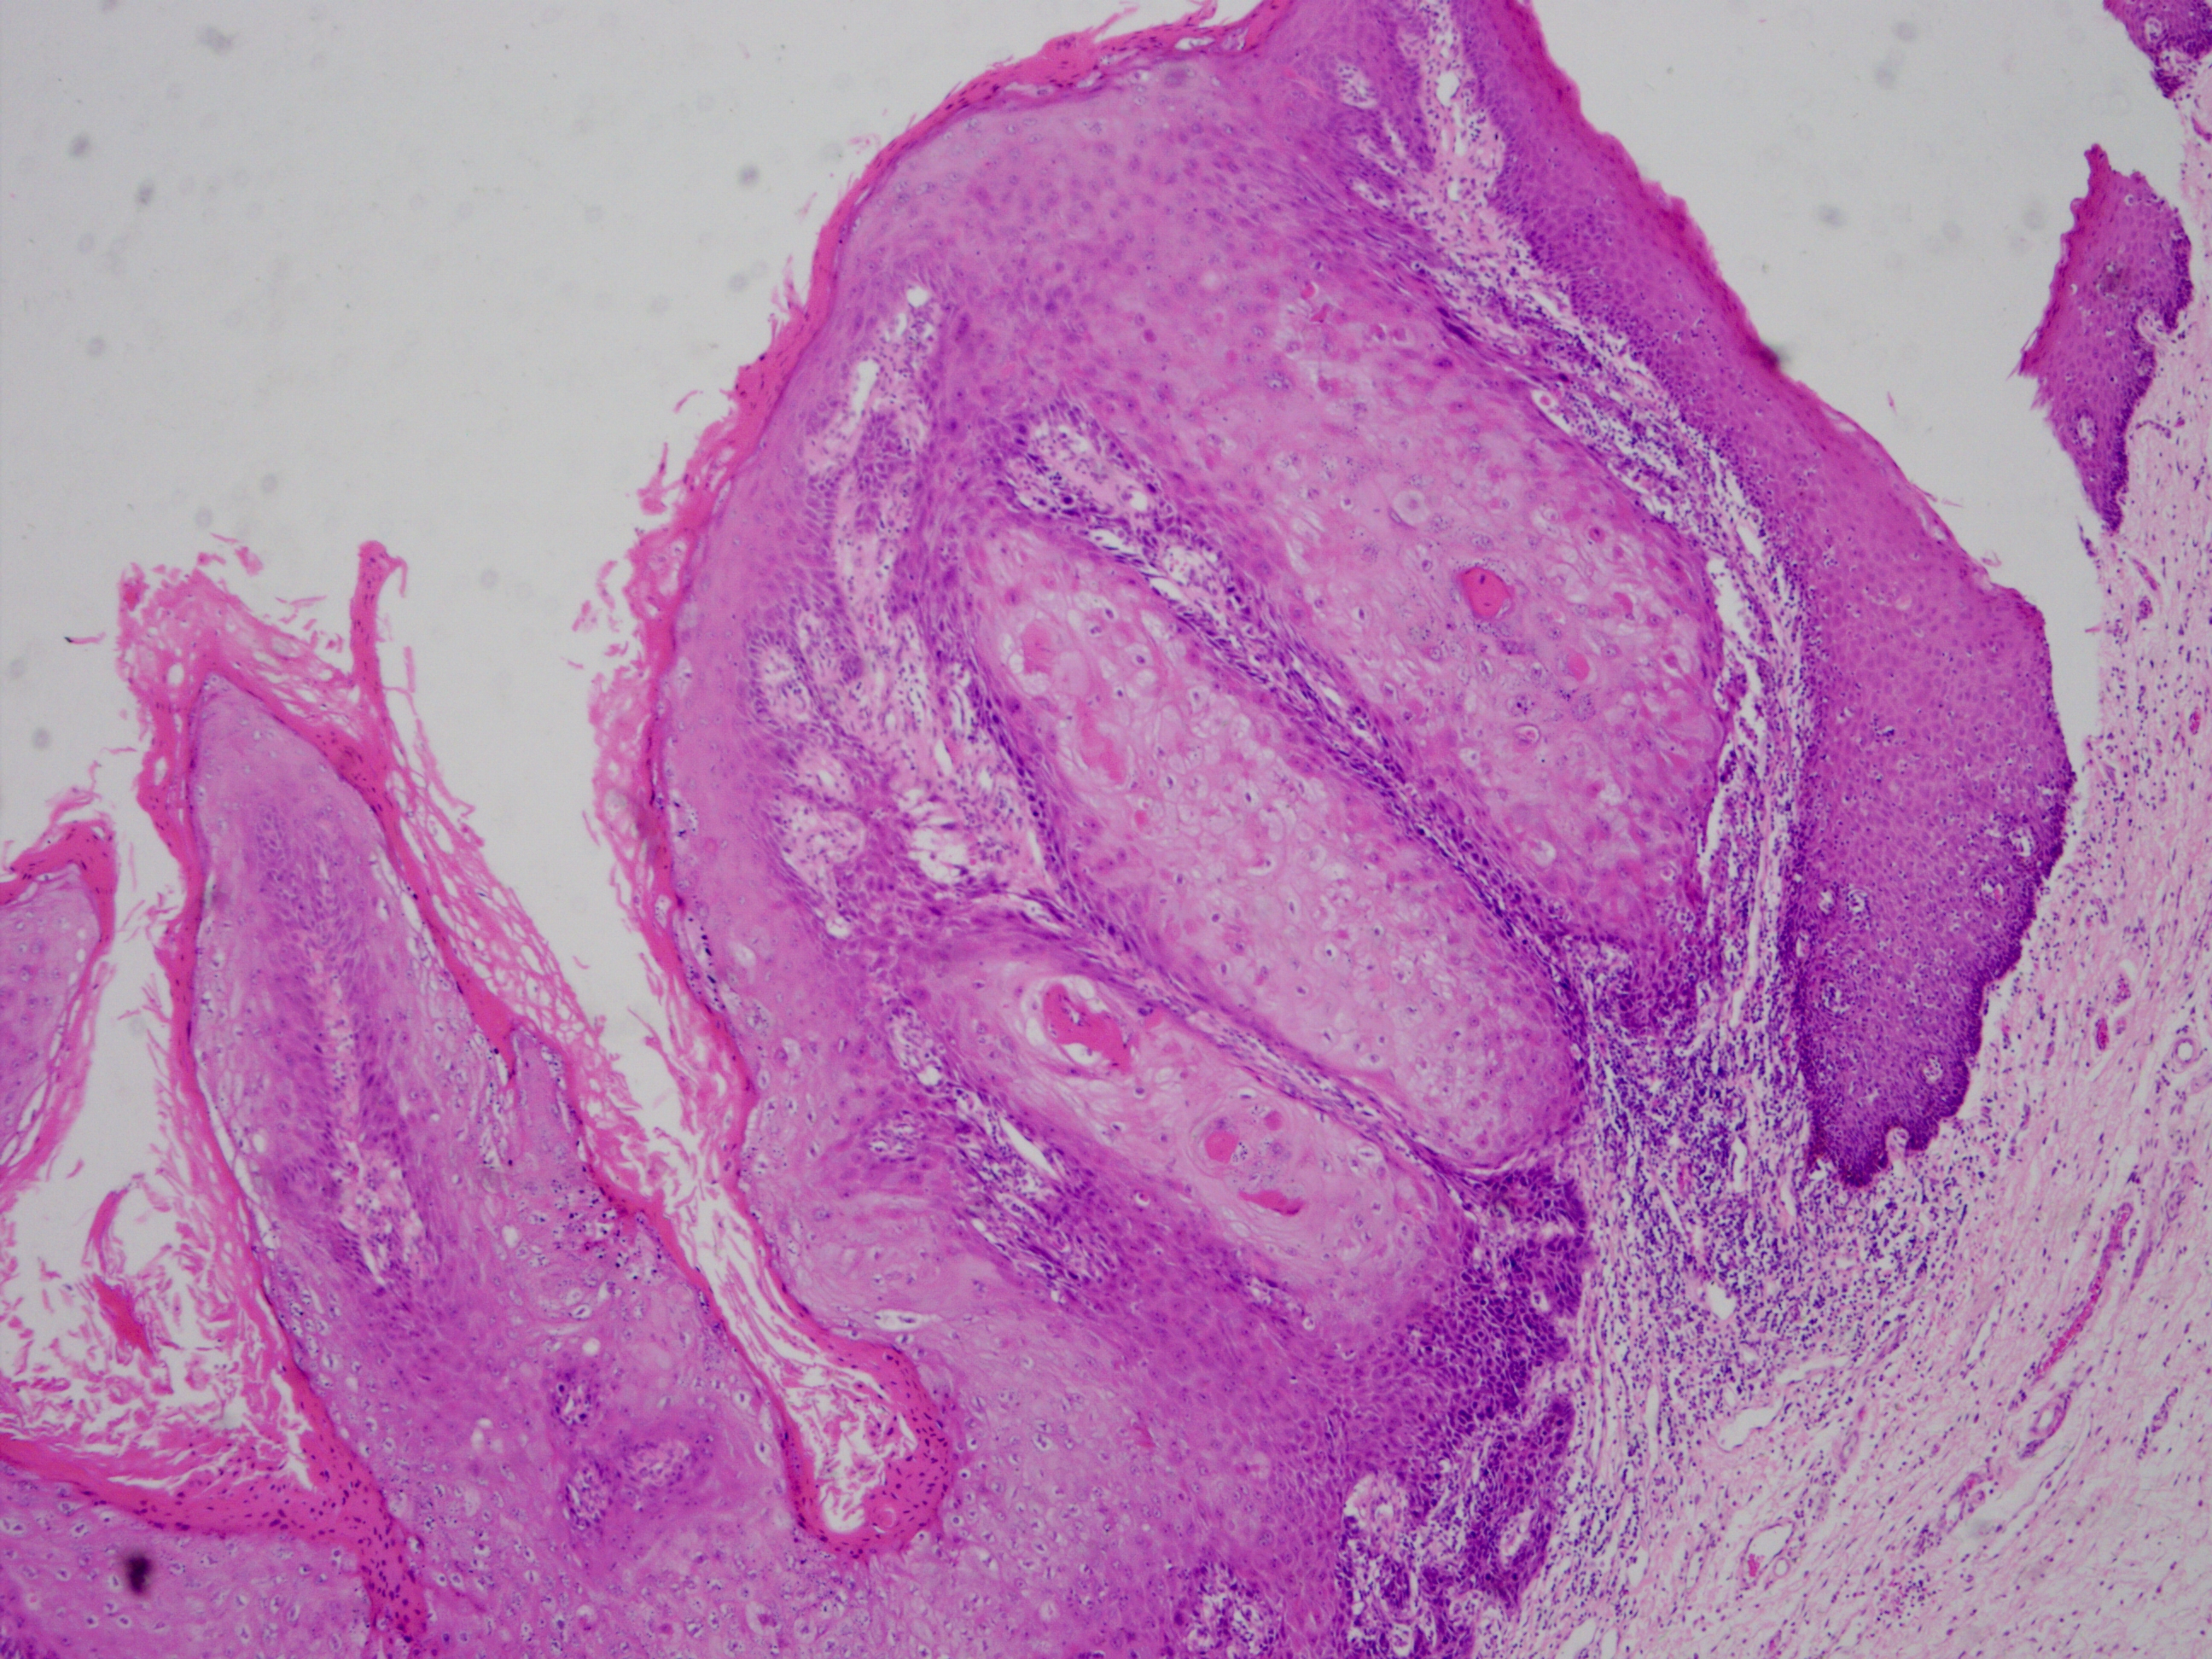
Image 1: H&E stain, original magnification ×40.
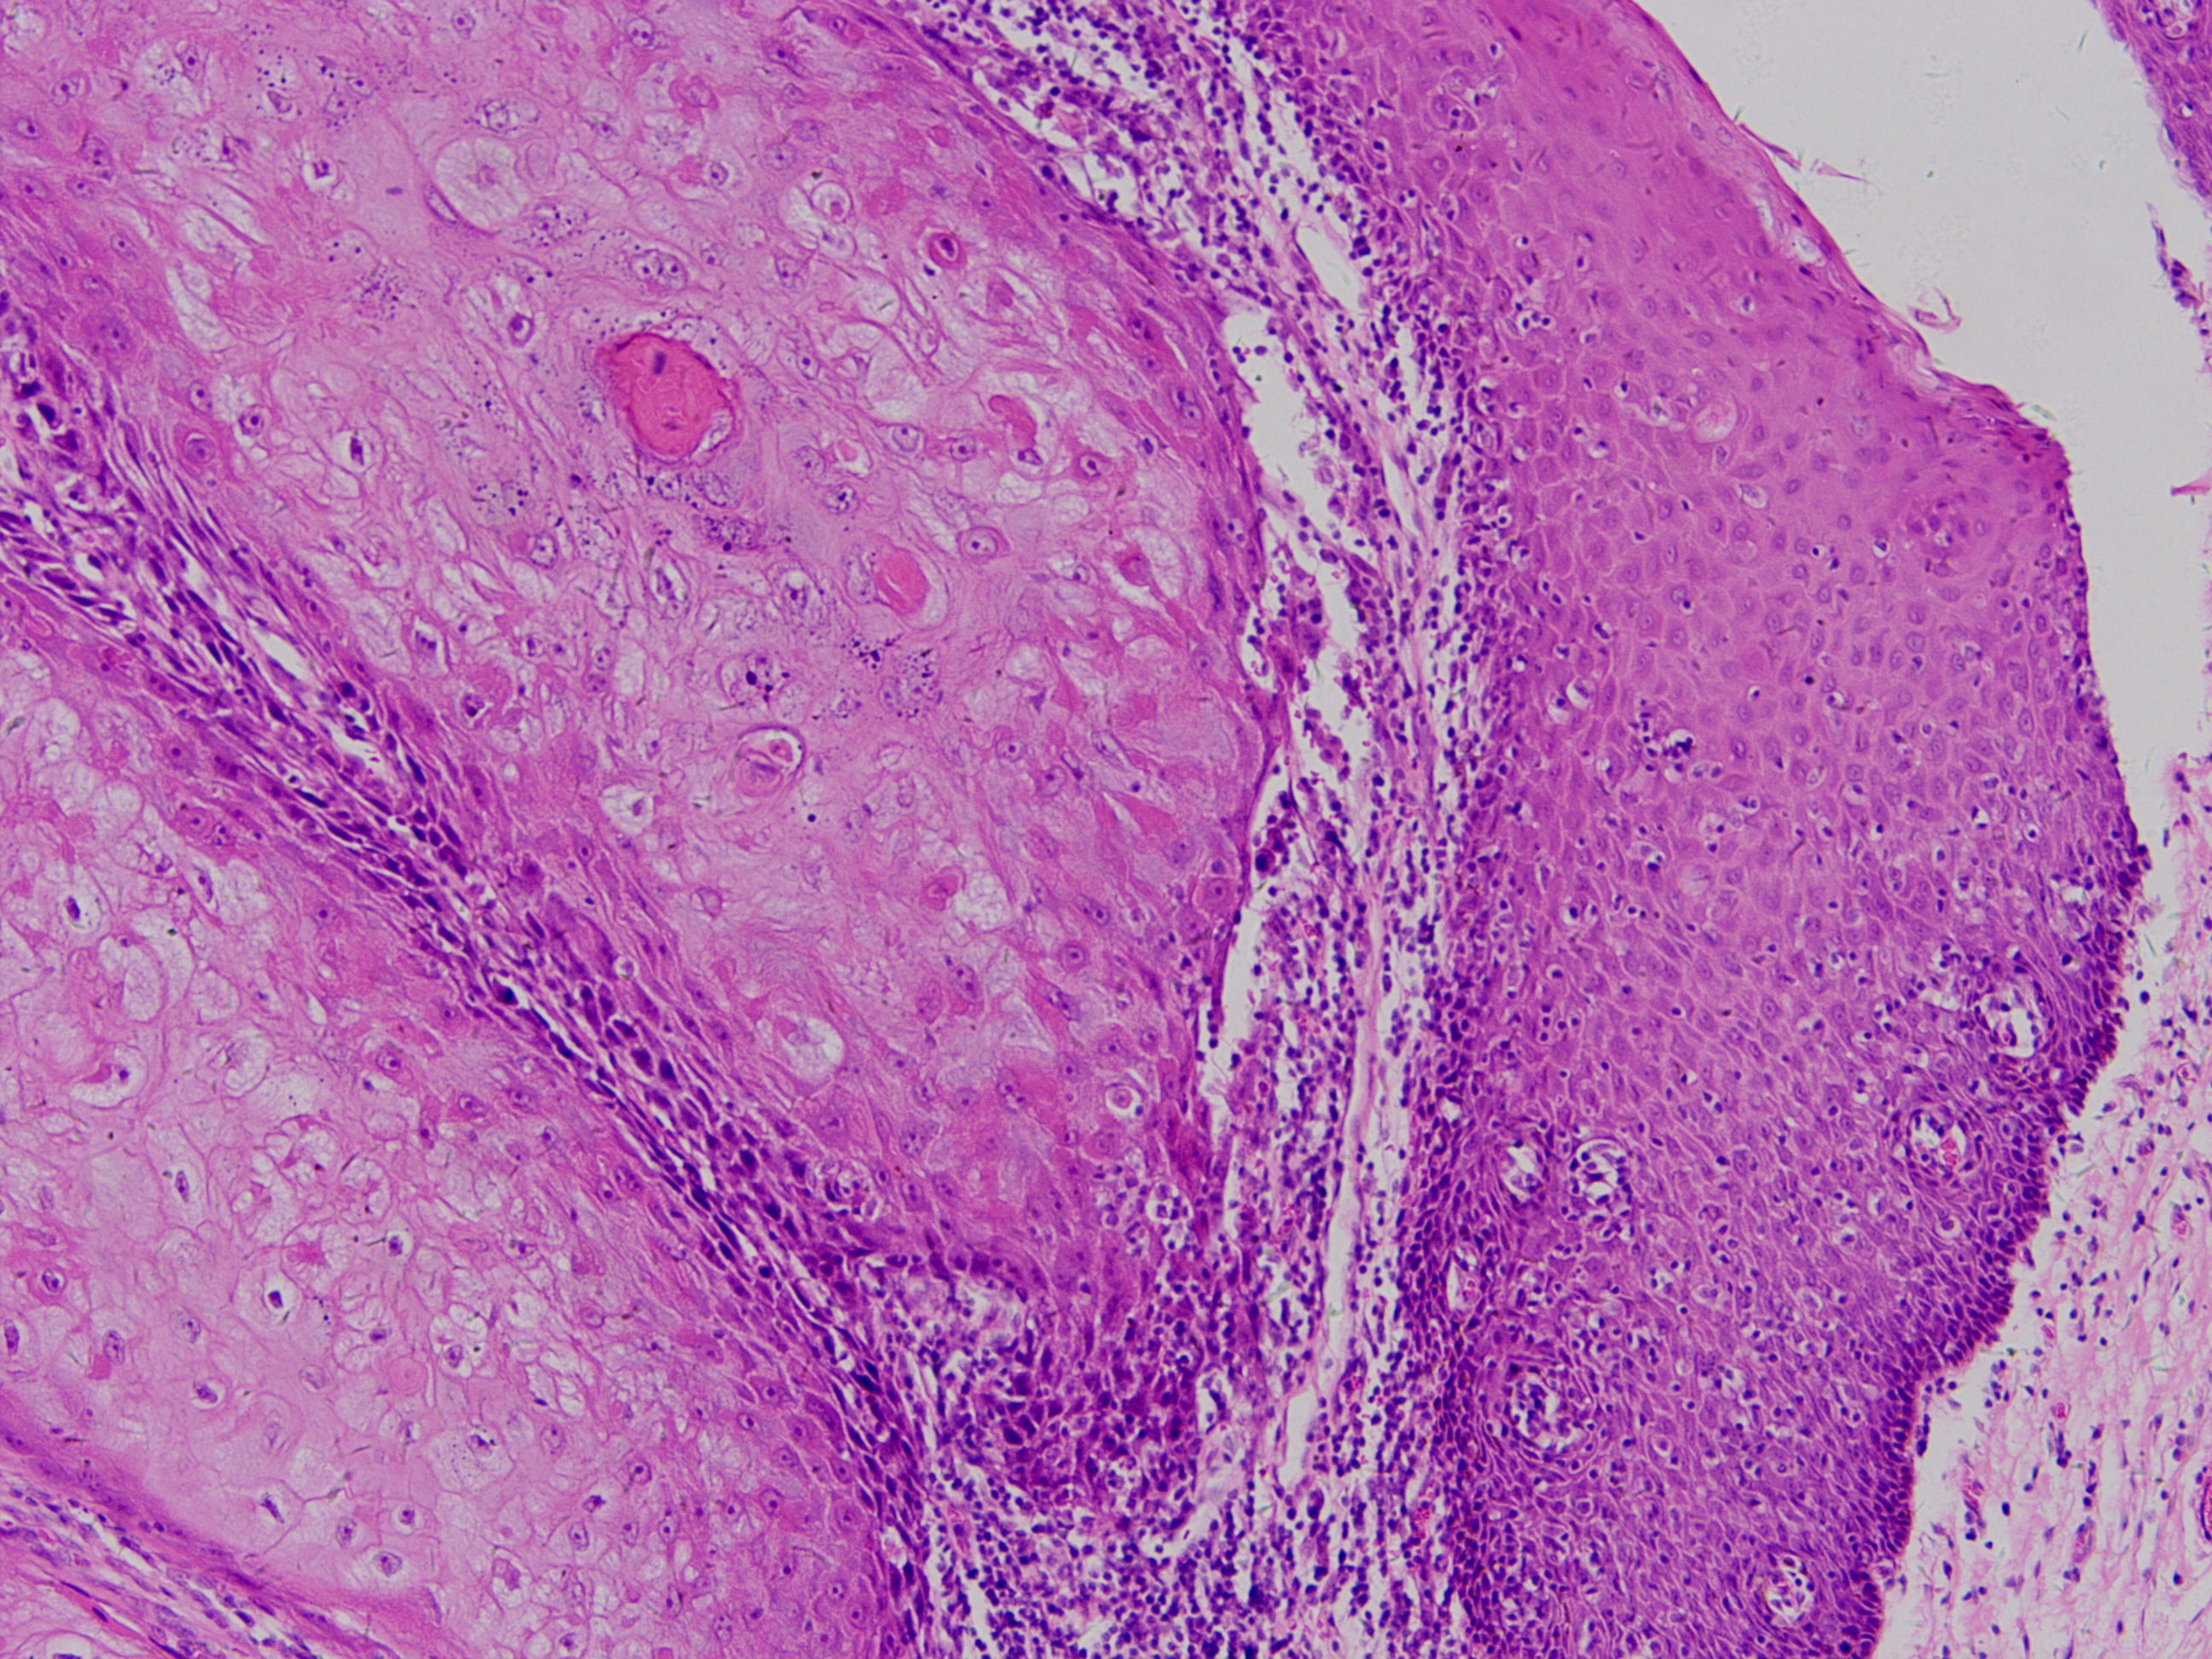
Image 2: H&E stain, original magnification ×100.
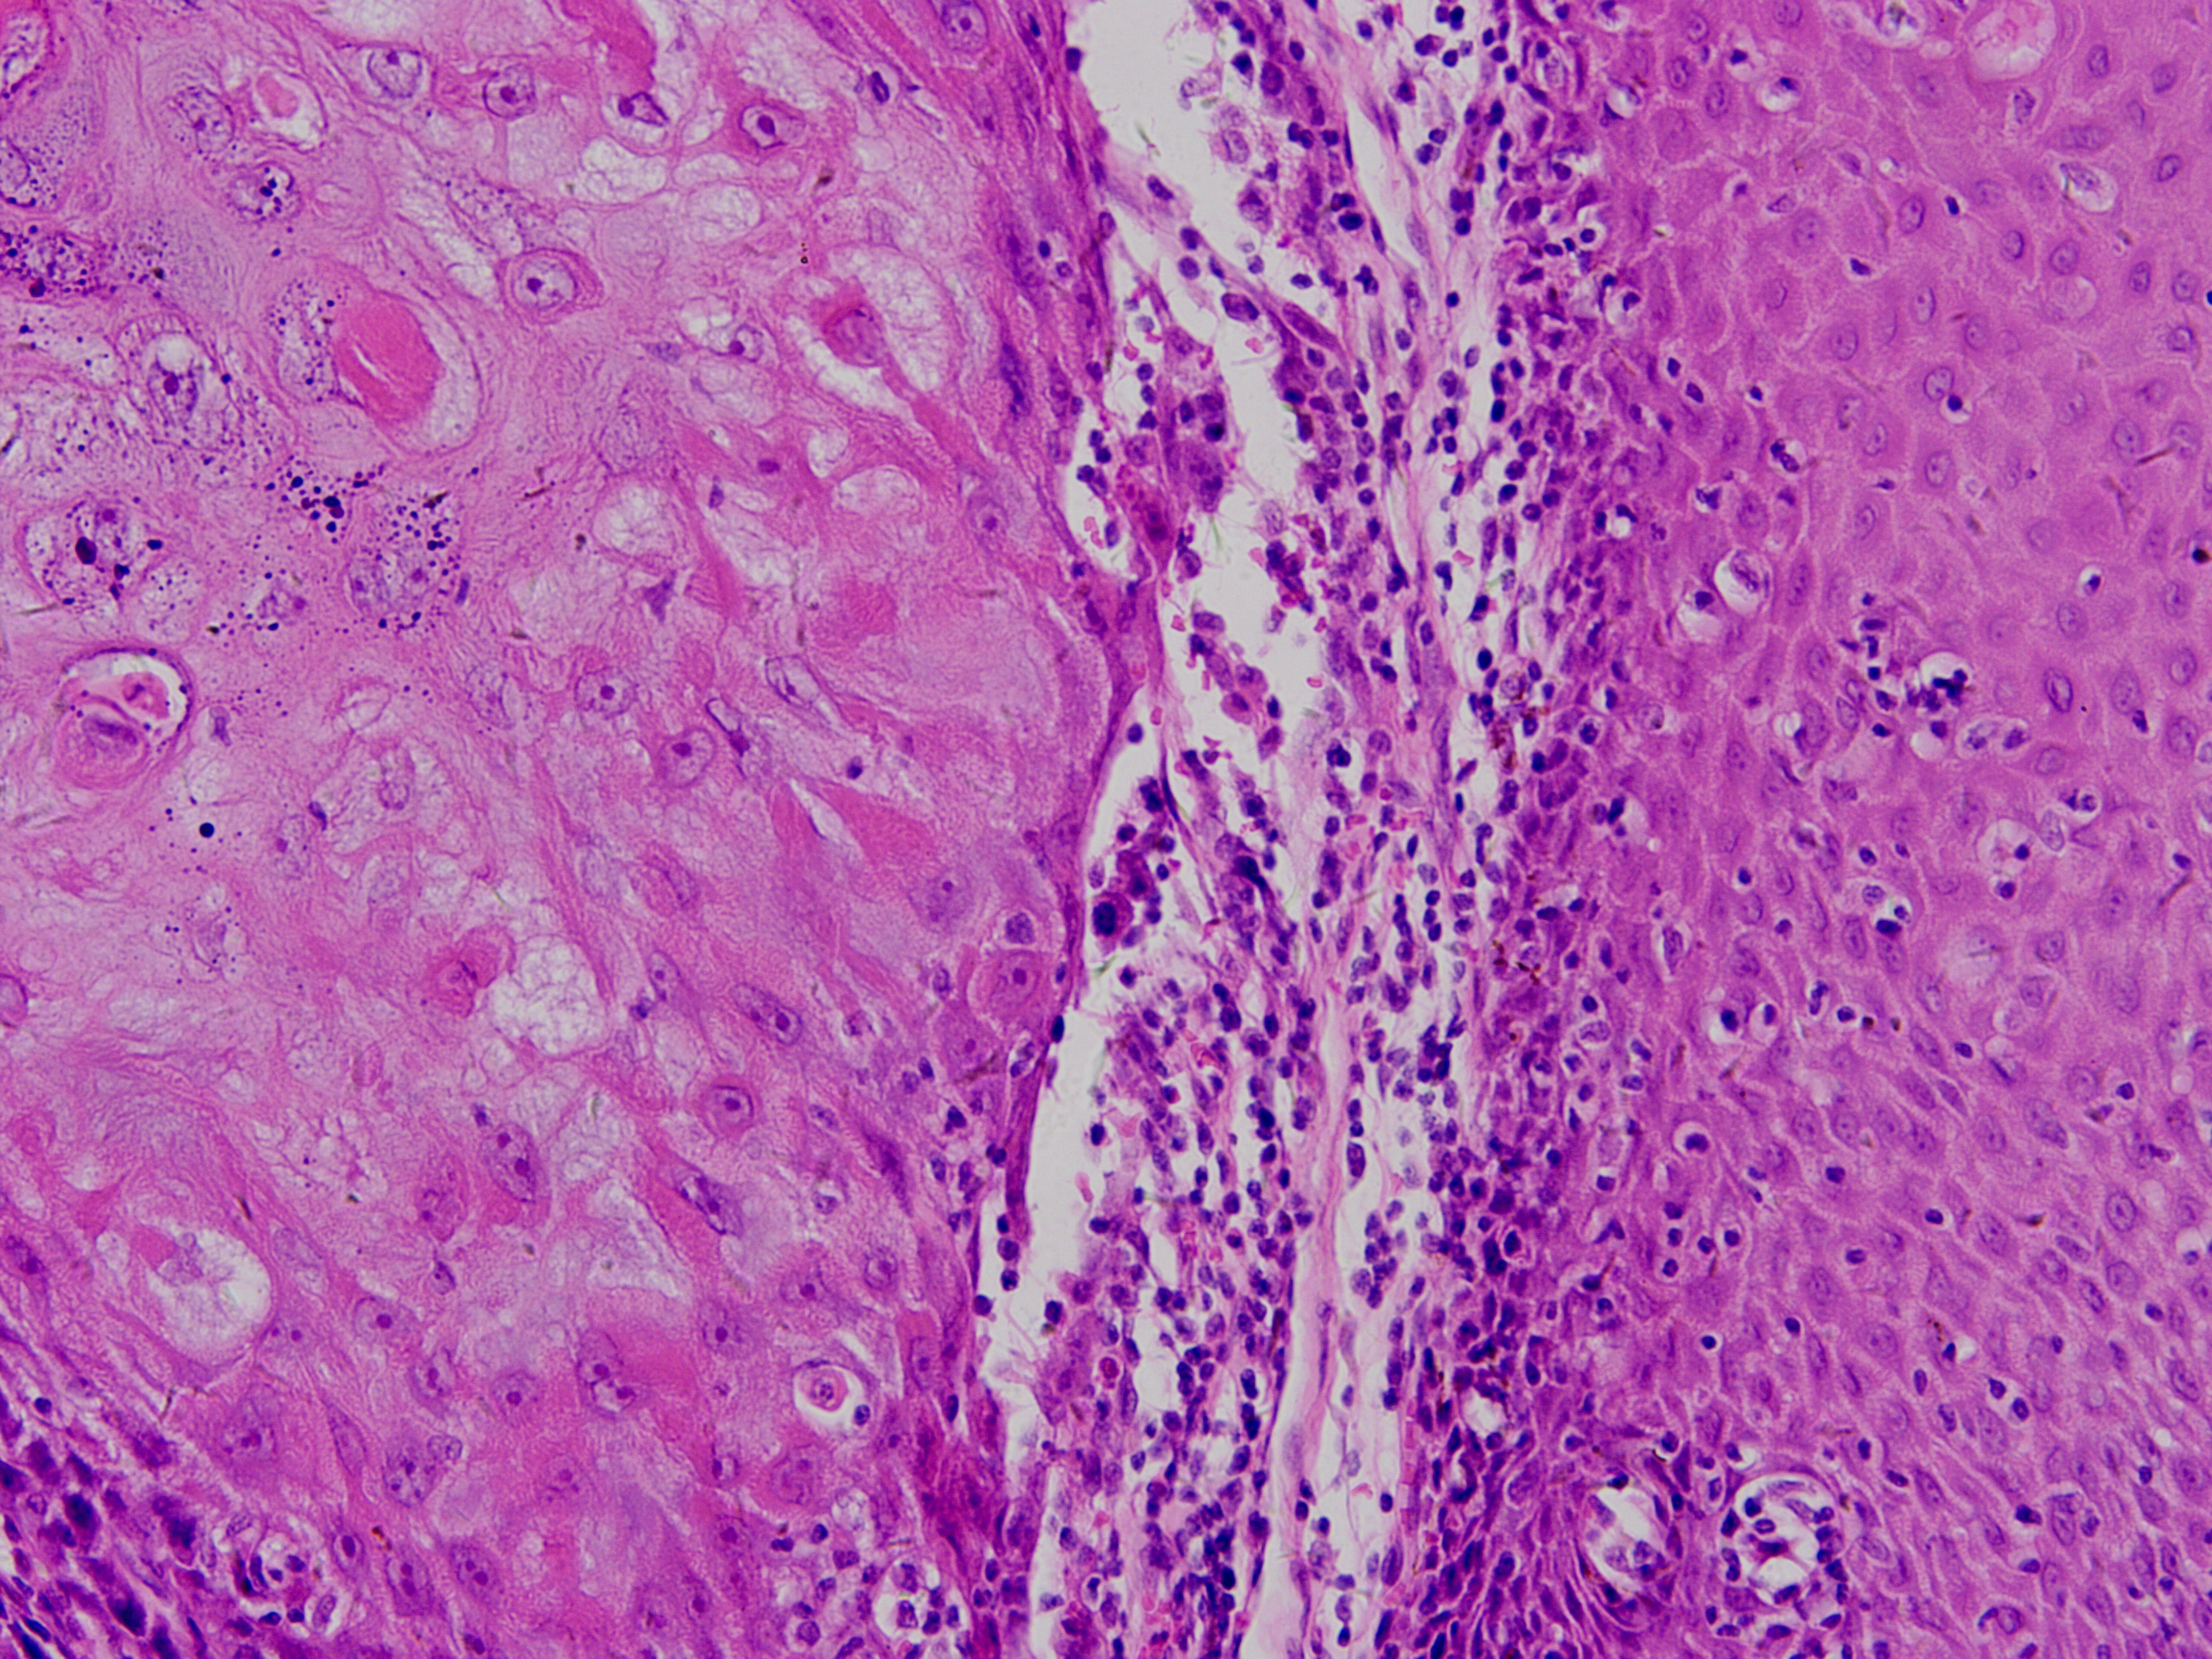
Image 3: H&E stain, original magnification ×200.
H&E-stained tissue from a patient who had surgery for a lesion of the gingiva or jaw. The photos show the lesion.
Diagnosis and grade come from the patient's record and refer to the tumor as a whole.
Pathology gave a diagnosis of well differentiated squamous cell carcinoma of the gingiva or jaw.